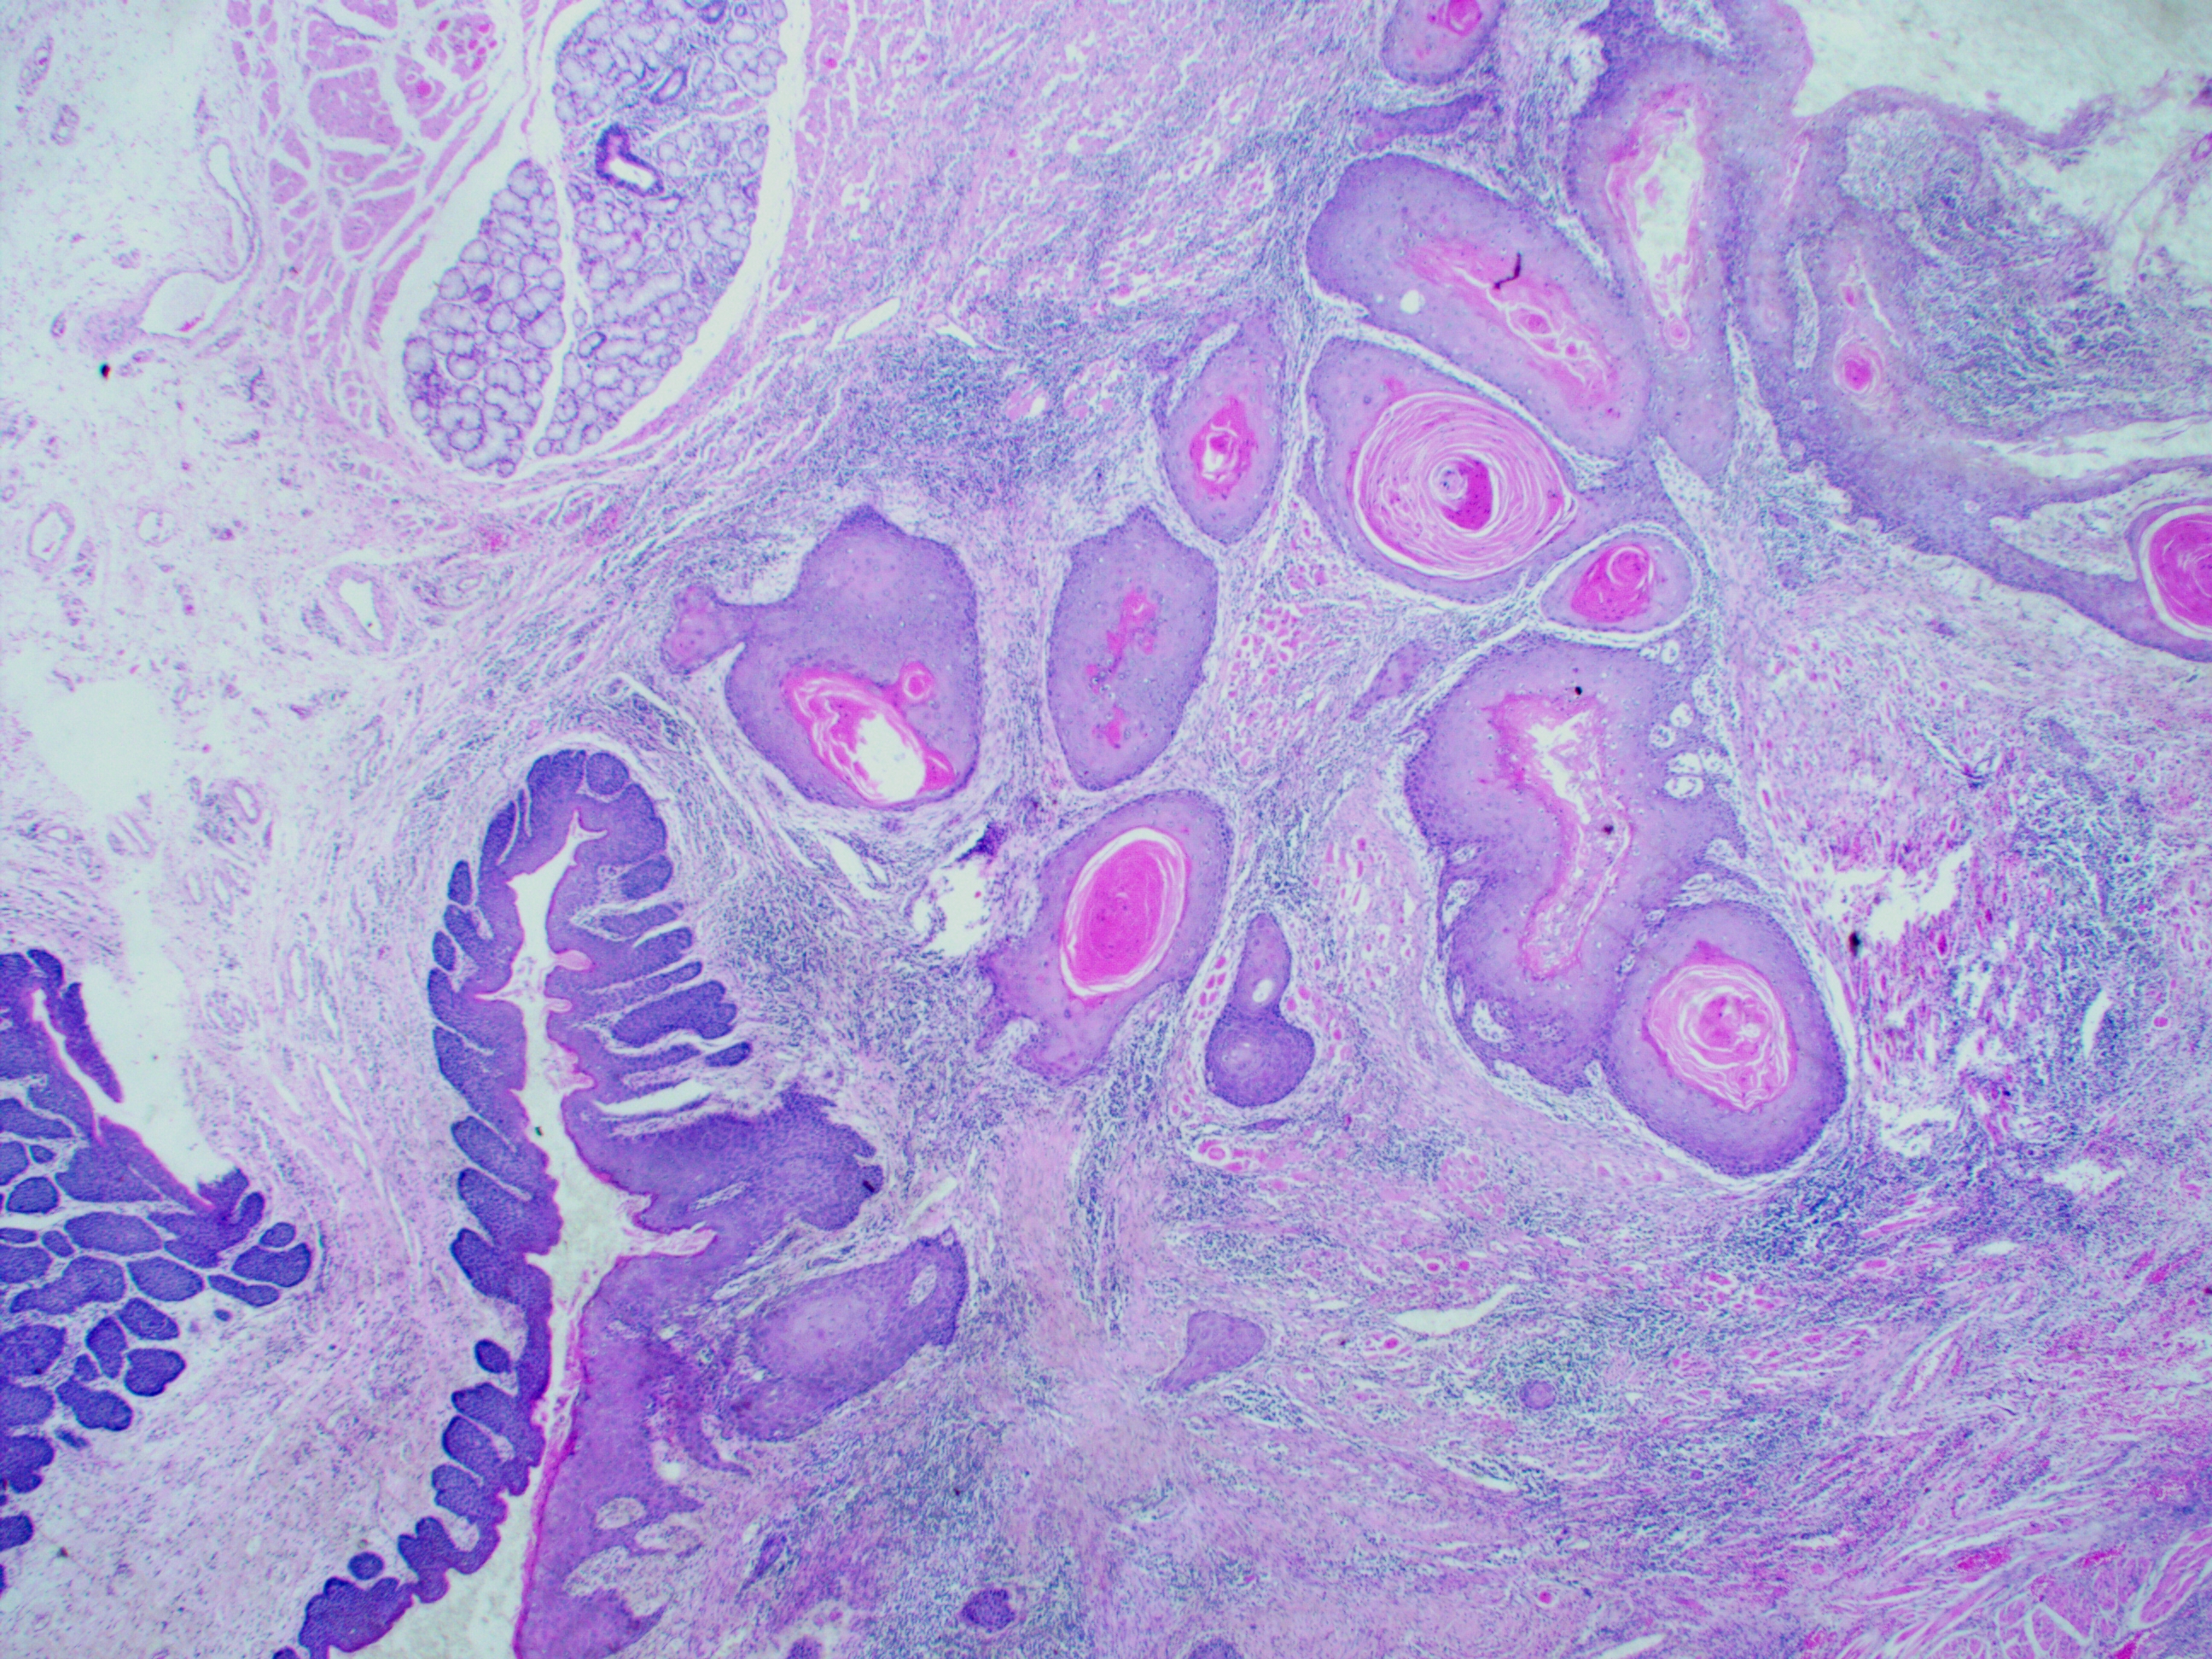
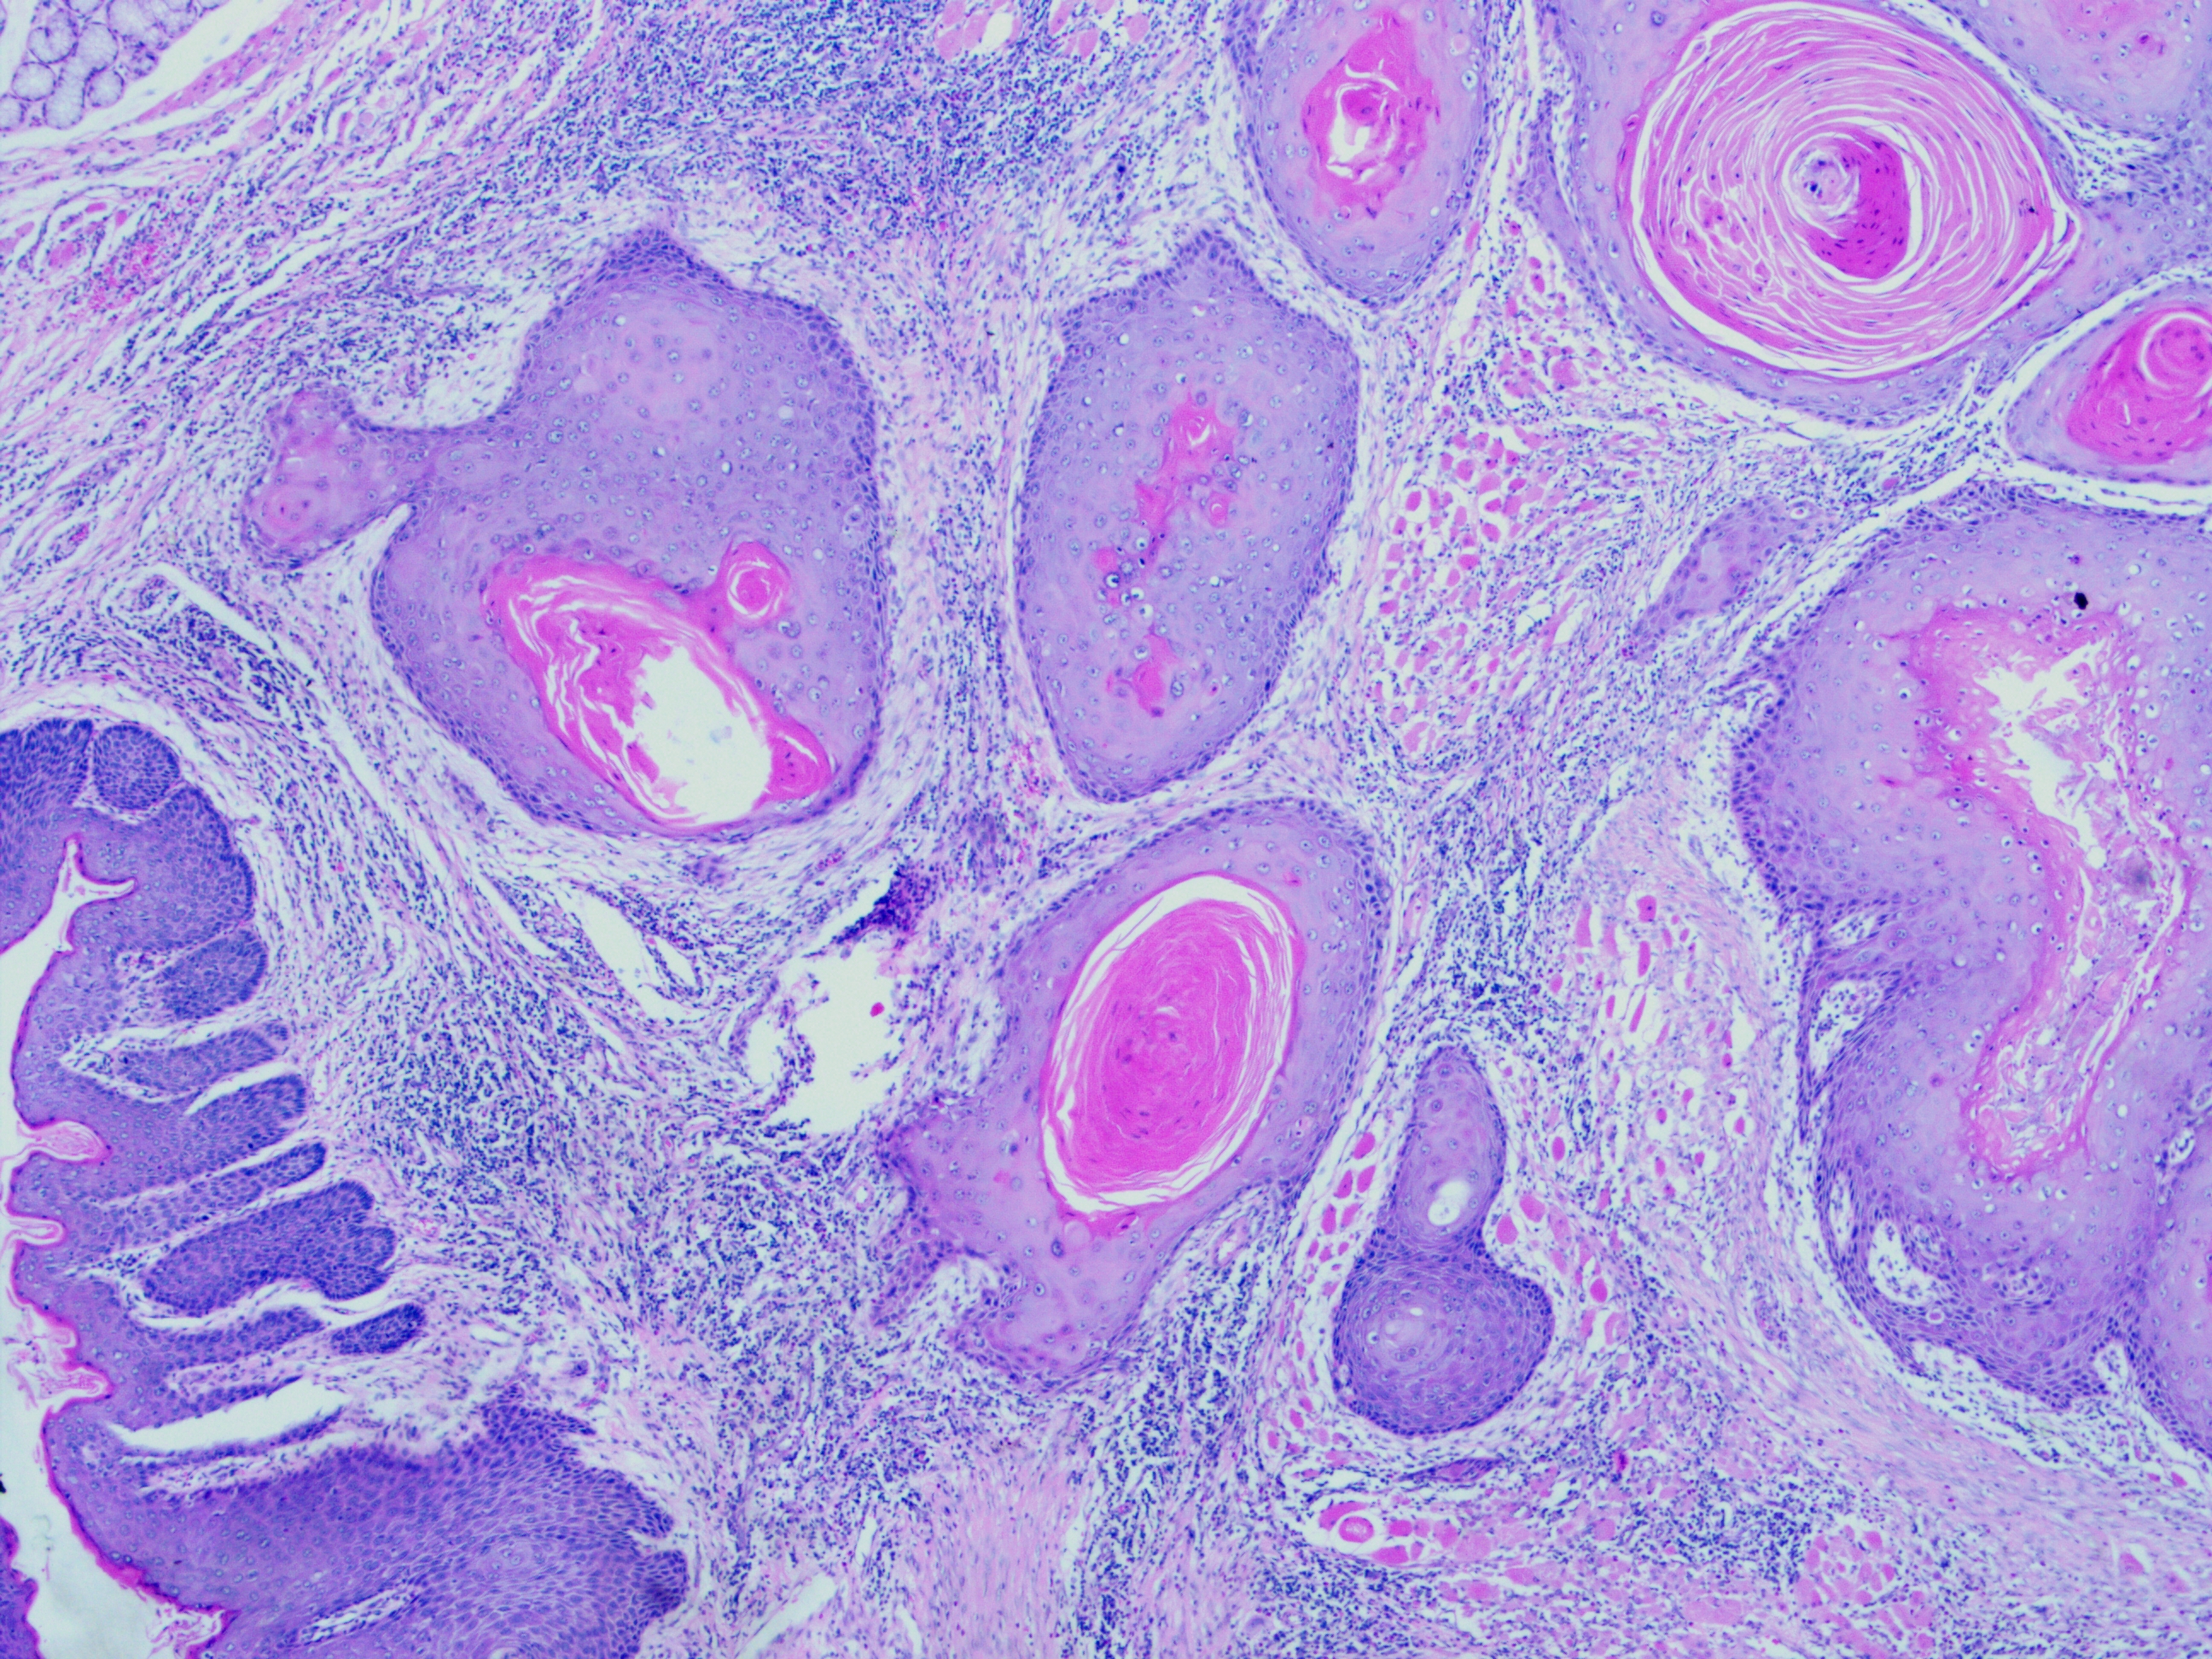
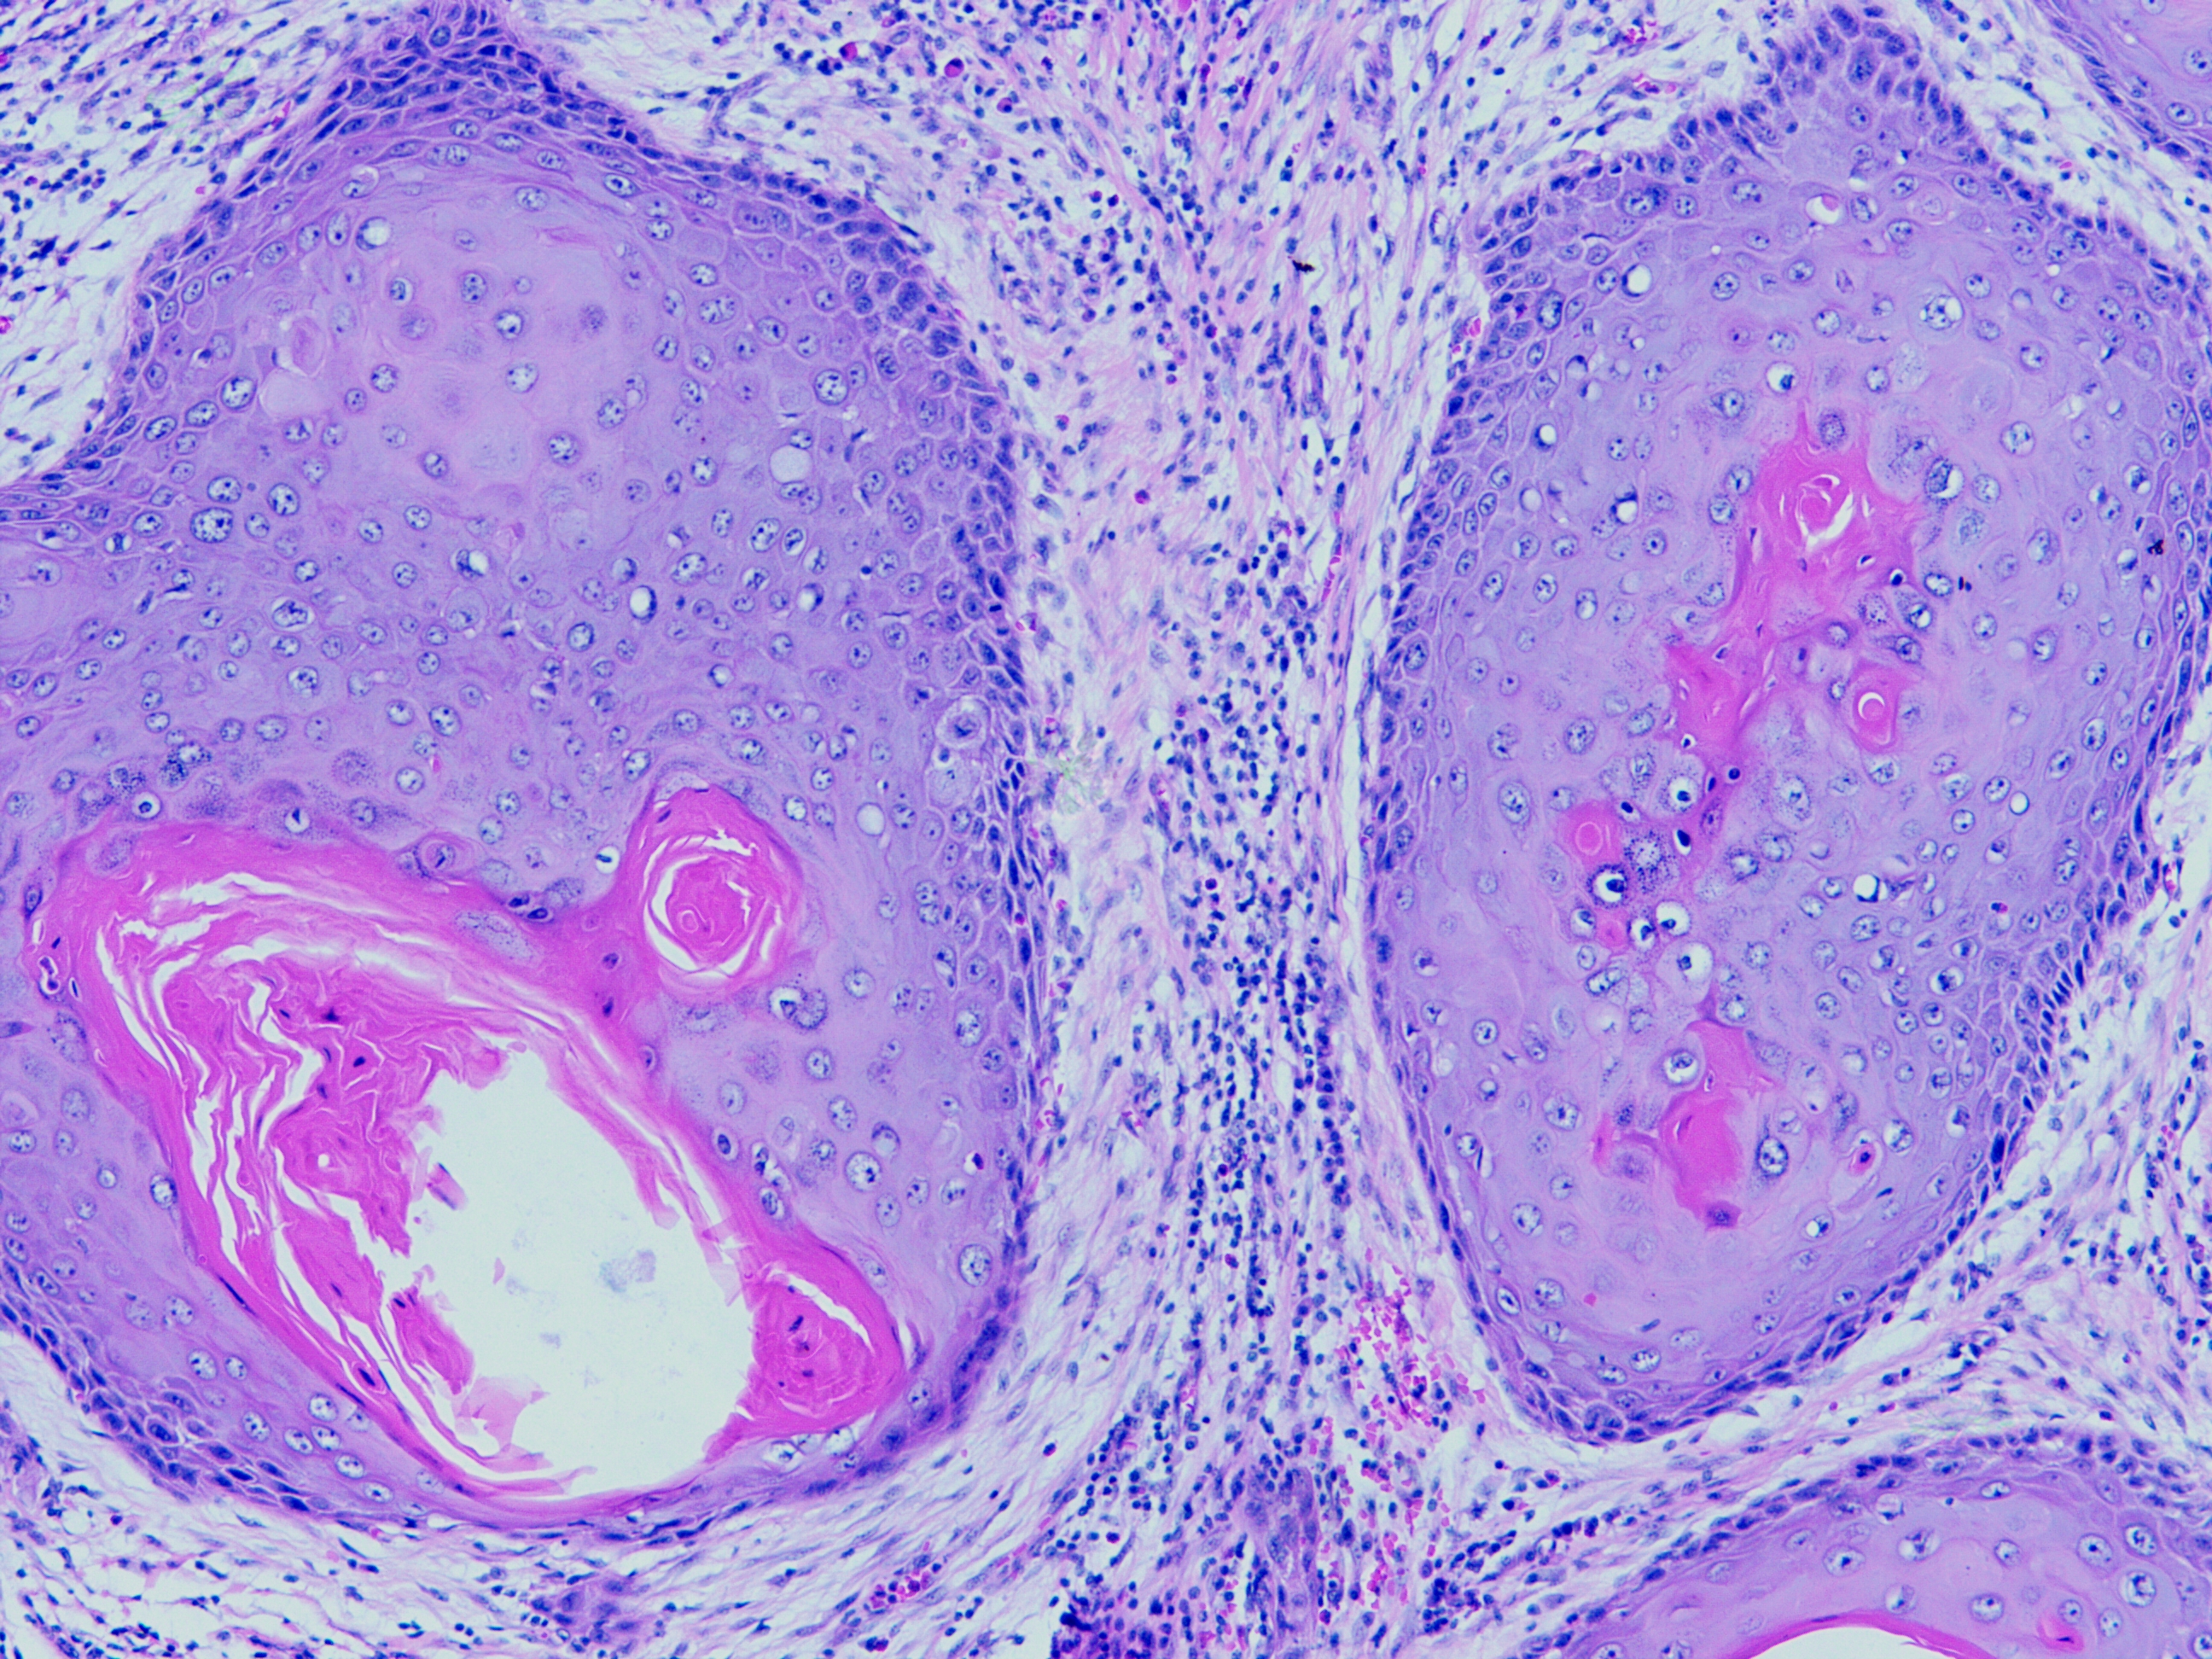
Paraffin section from the tongue, H&E: three microscope photos from the center of the lesion at ×20, ×40 and ×100, in that order.
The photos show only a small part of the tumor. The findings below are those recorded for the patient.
Pathology gave a diagnosis of well differentiated oral squamous cell carcinoma. The record shows no perineural invasion, vascular invasion or metastasis to head and neck lymph nodes. The surgical margin was negative.